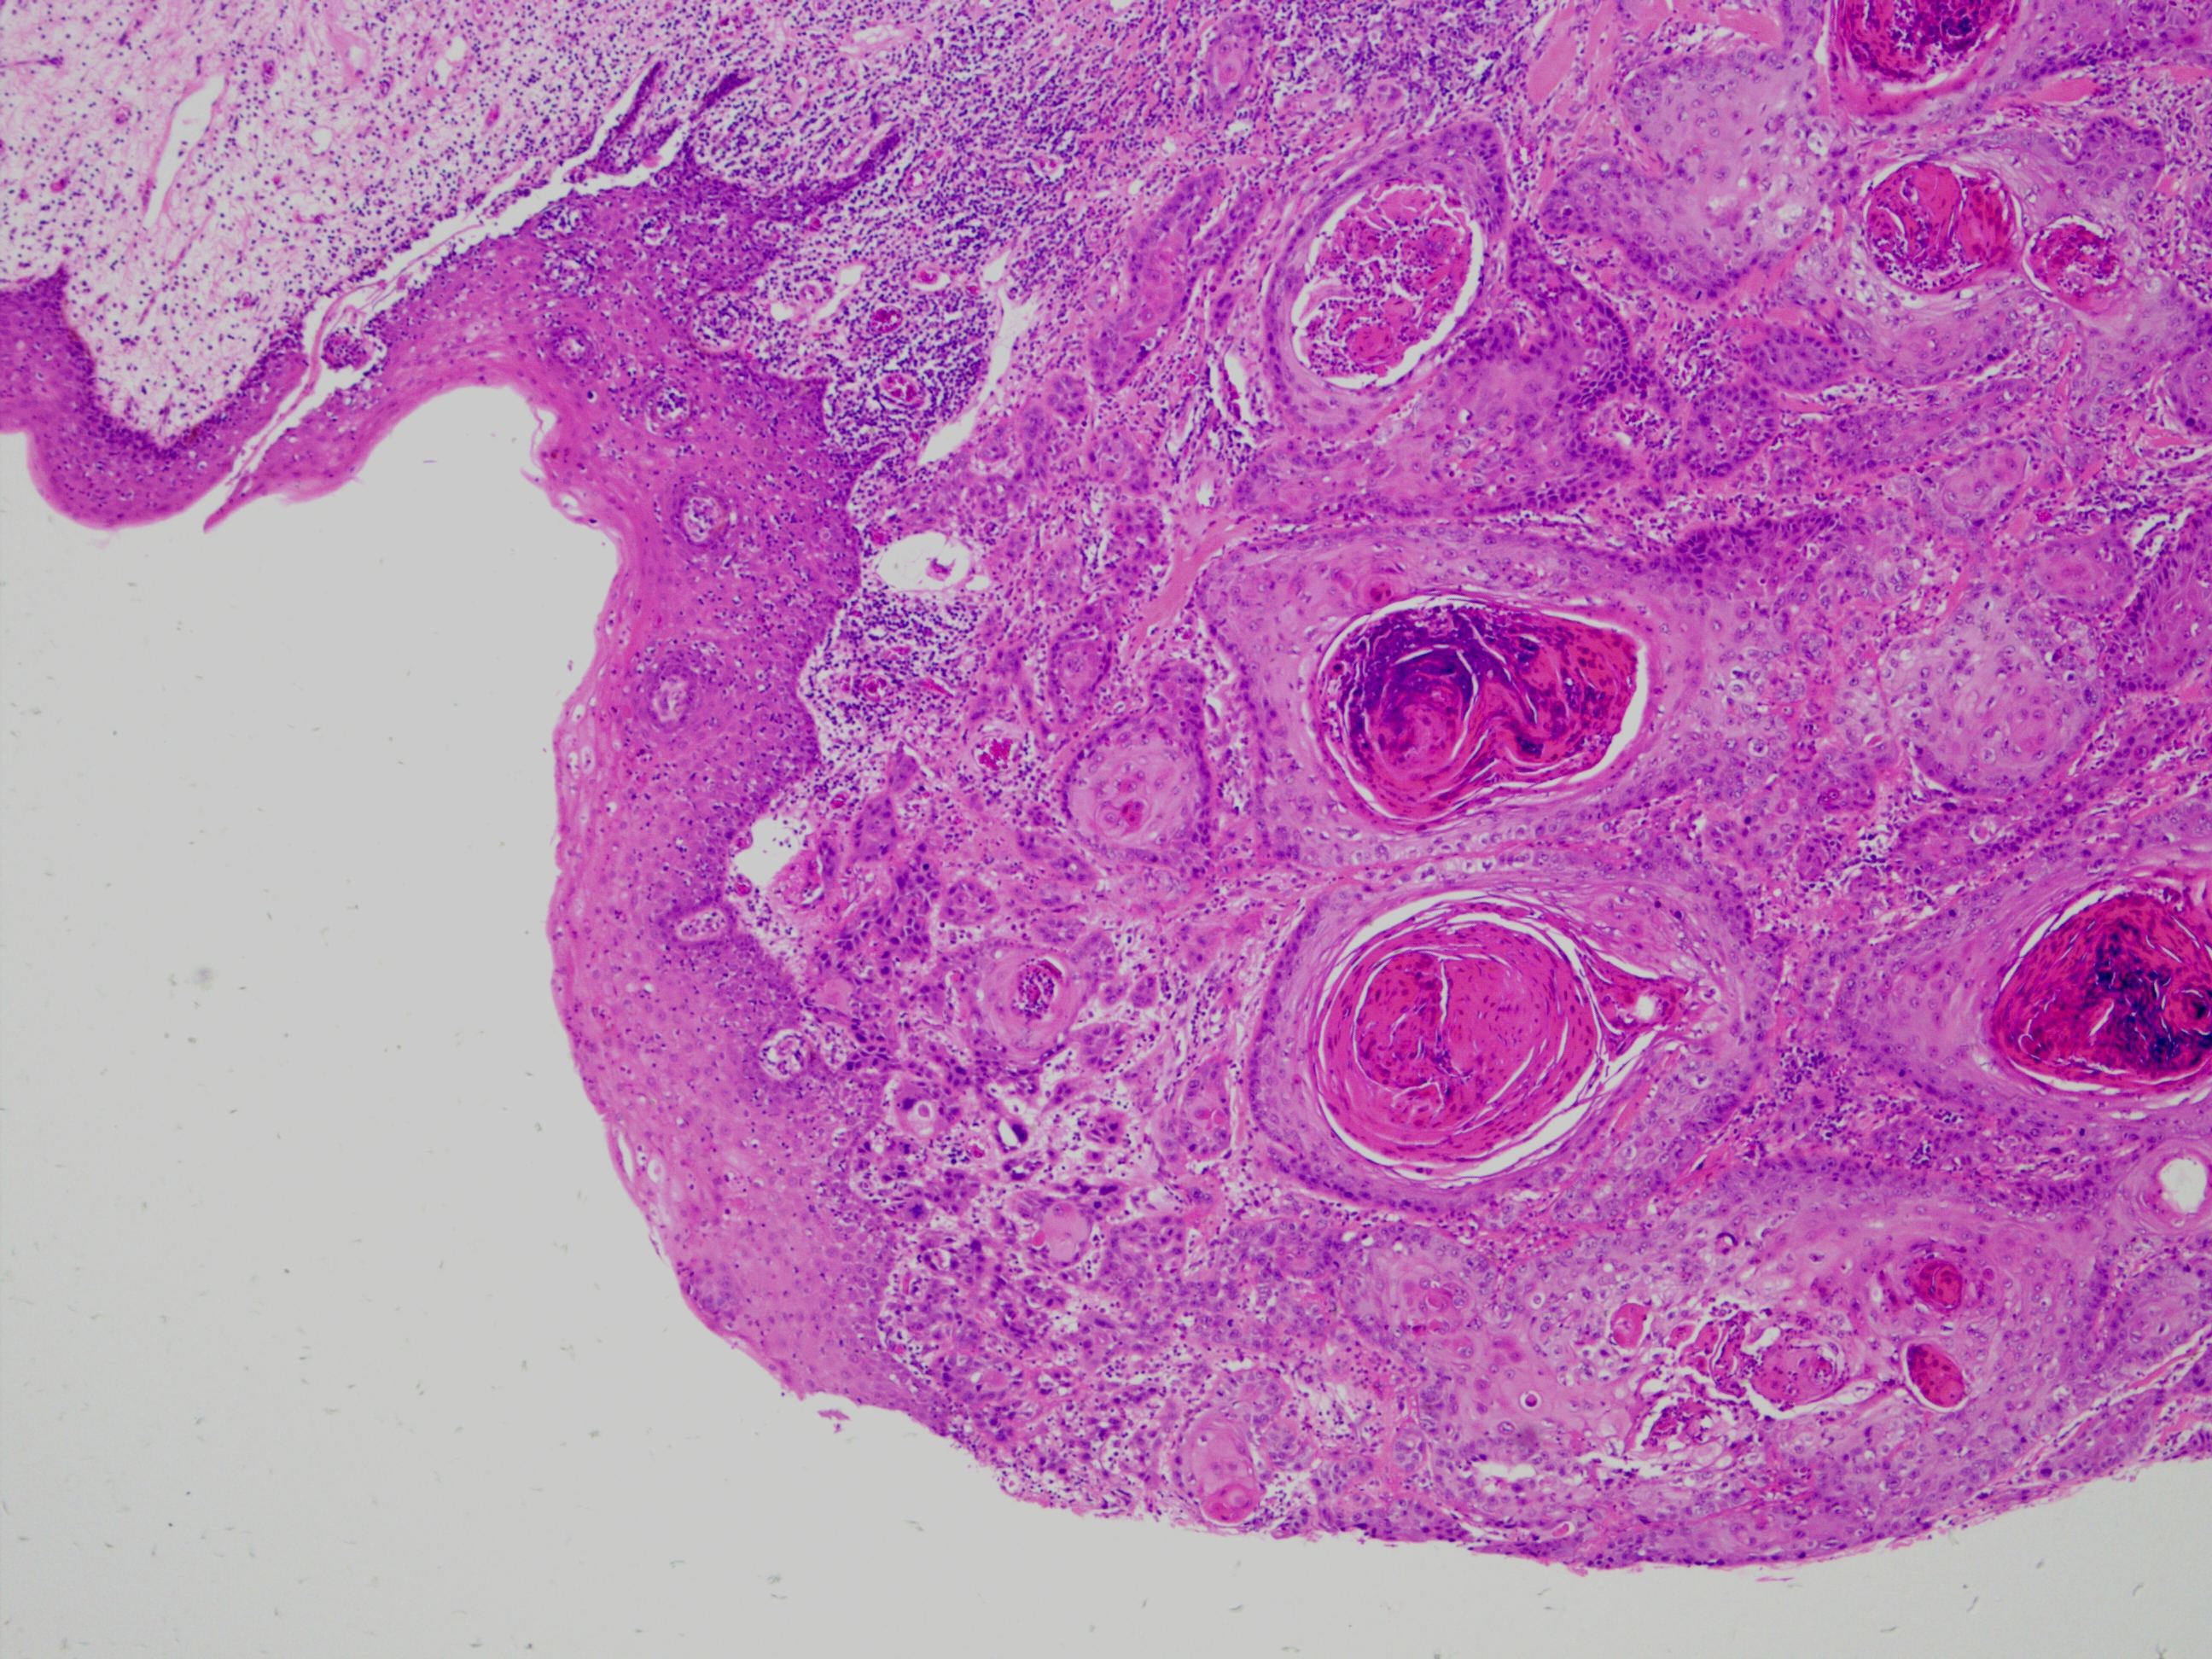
View 1: 4x objective.
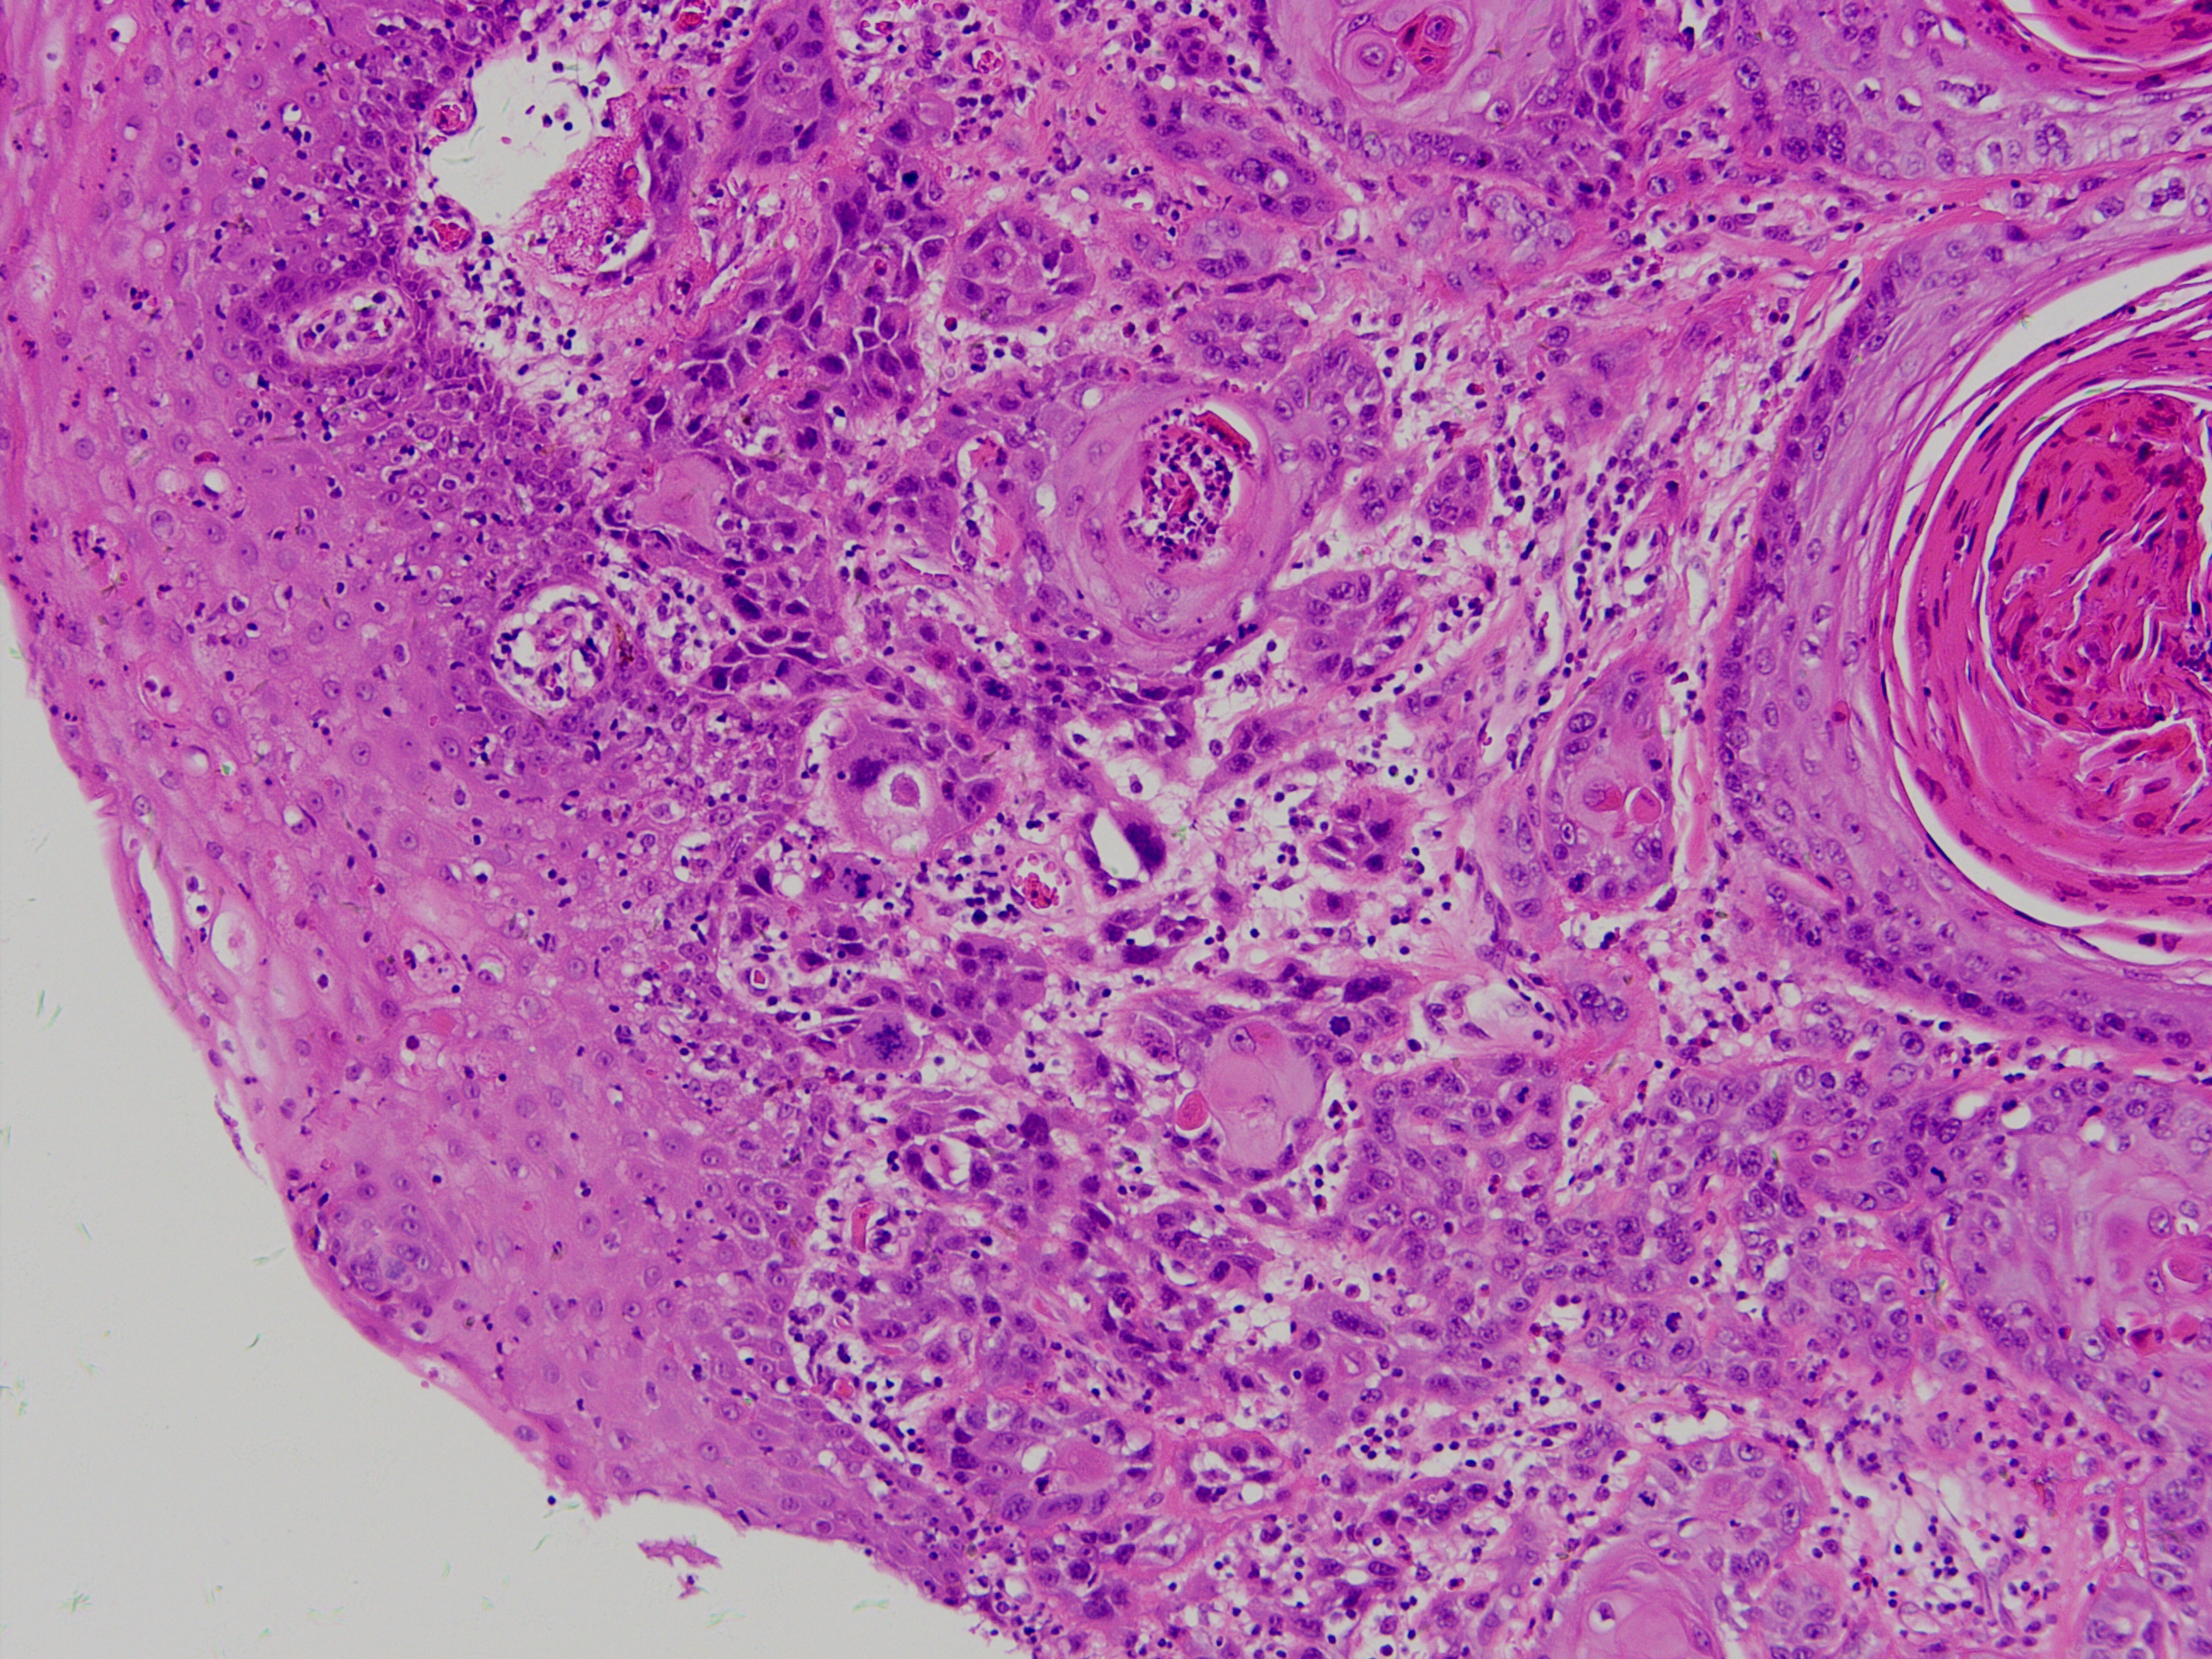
View 2: 10x objective.
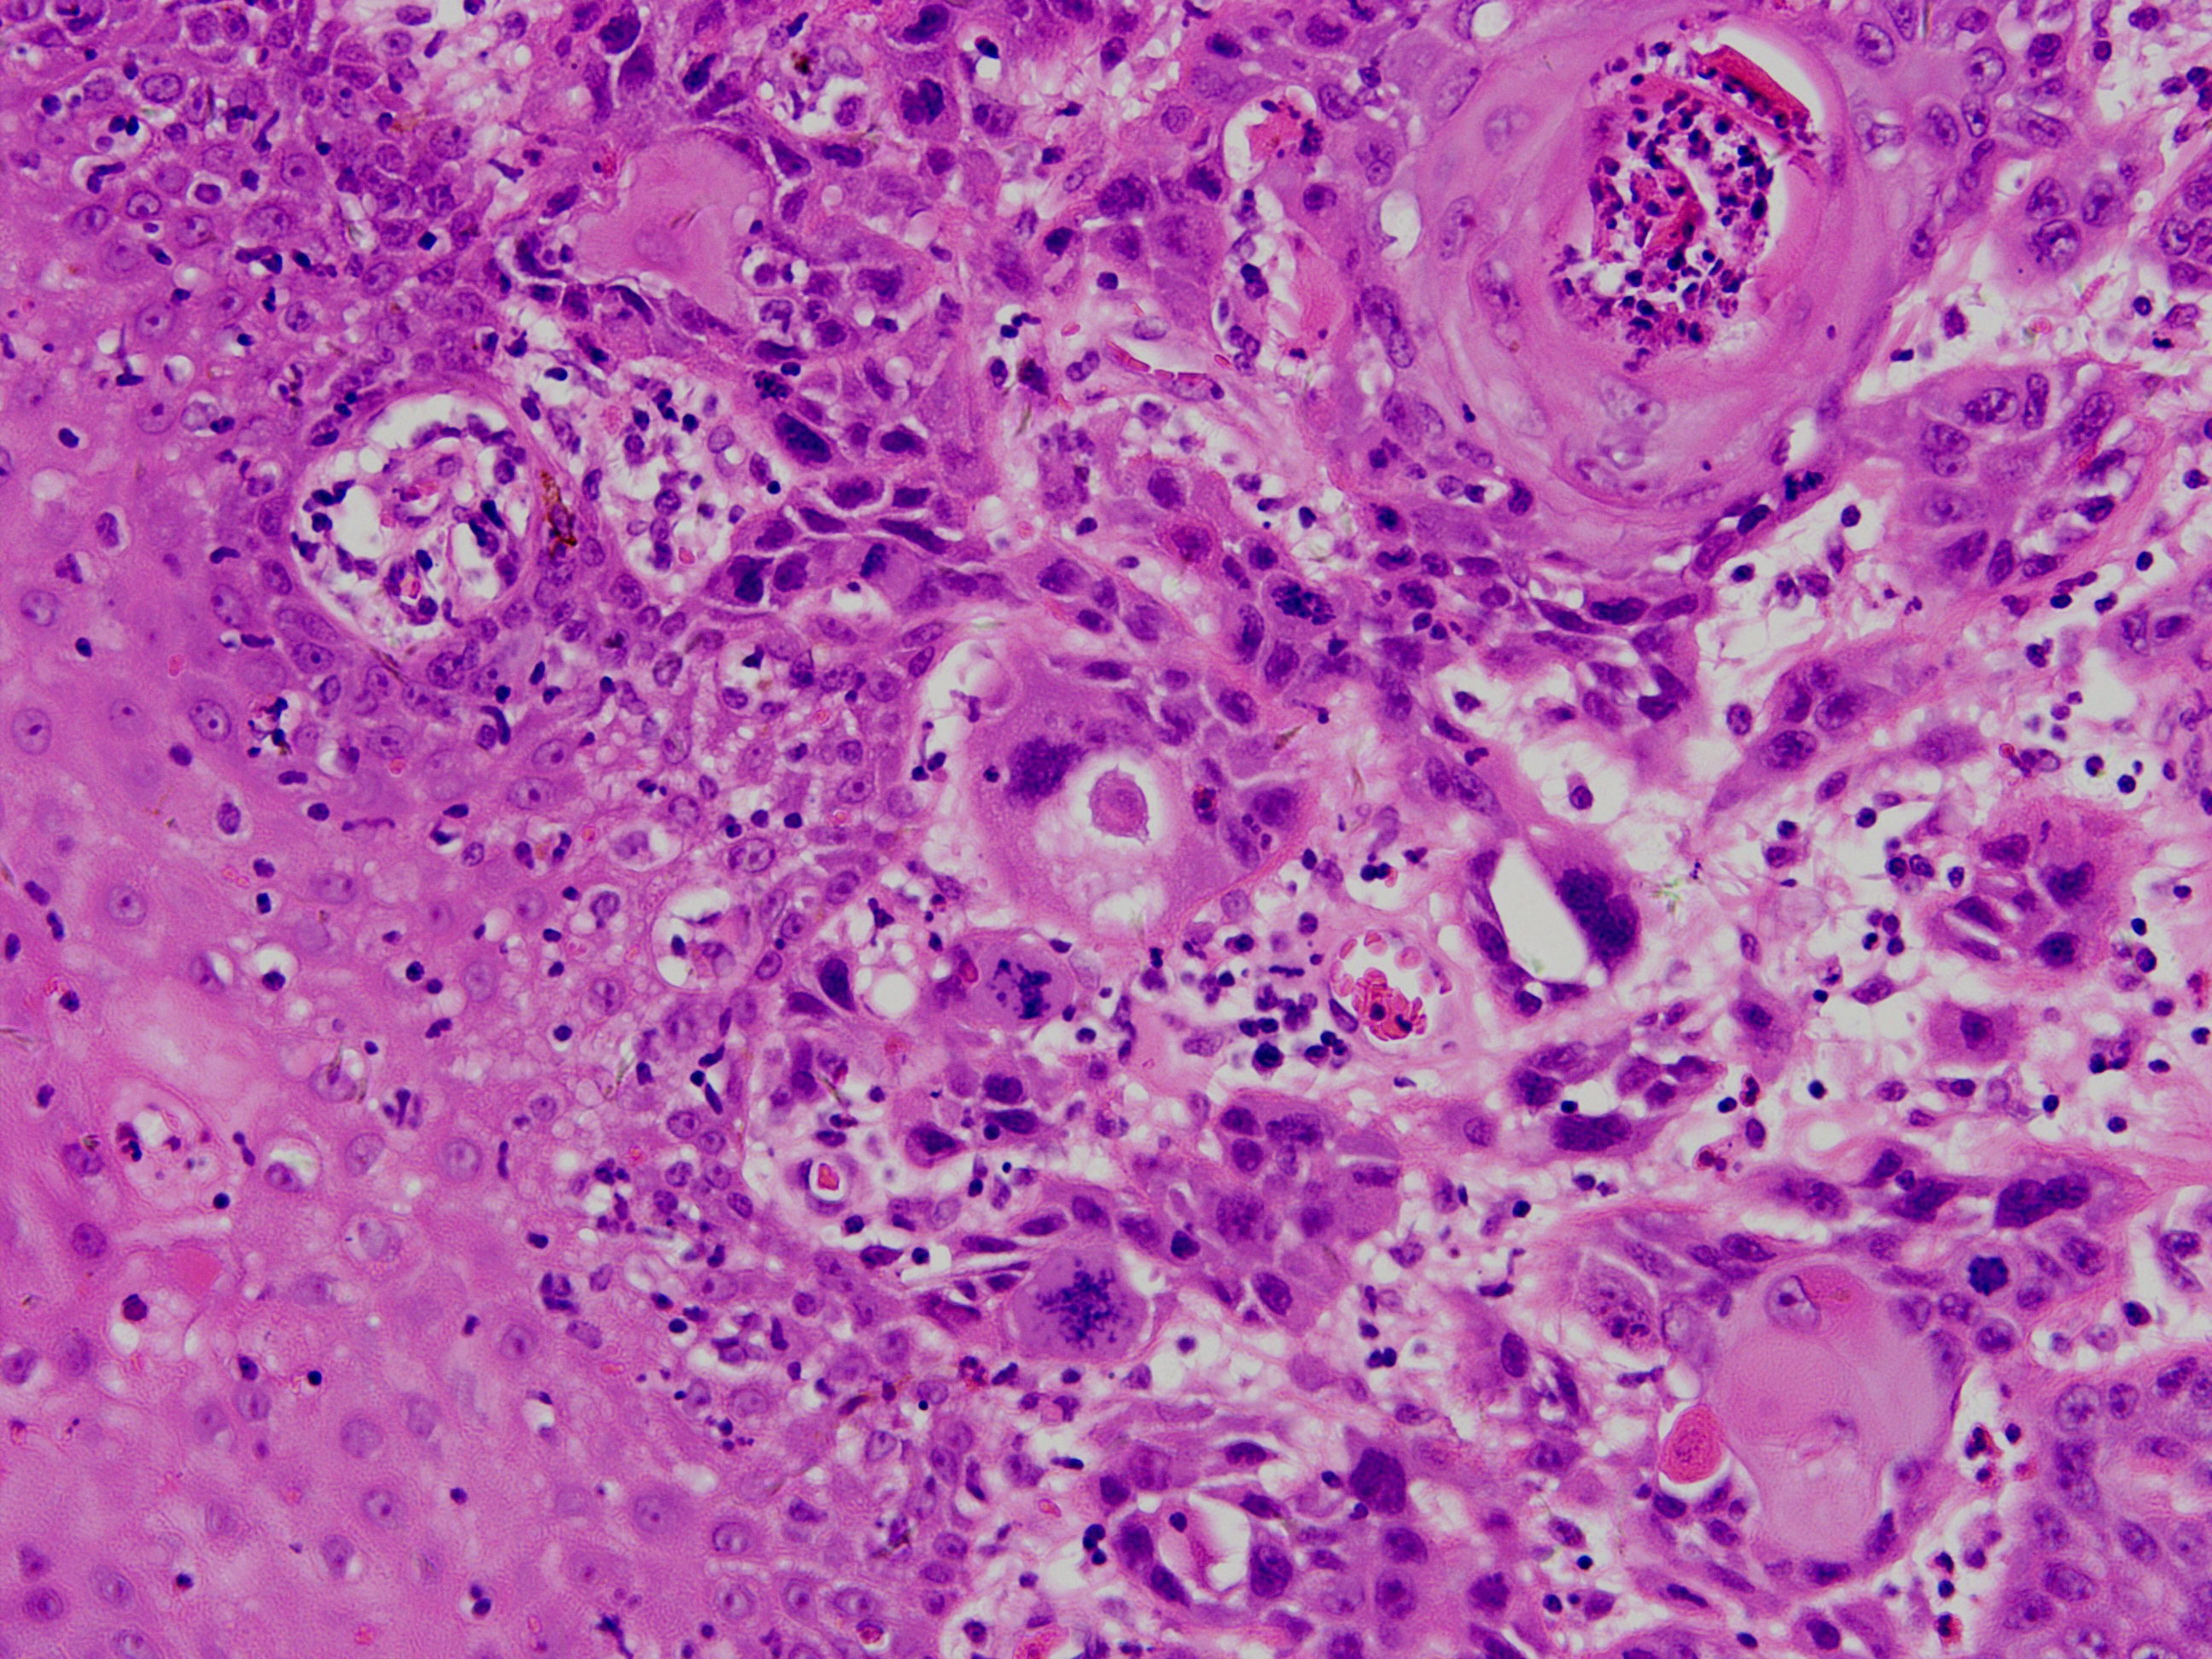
View 3: 20x objective.
H&E-stained tissue from a patient who had surgery for a lesion of the tongue. The photos show the lesion.
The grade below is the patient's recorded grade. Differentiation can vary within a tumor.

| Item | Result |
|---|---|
| Diagnosis | oral squamous cell carcinoma |
| Tumor differentiation | poorly differentiated |